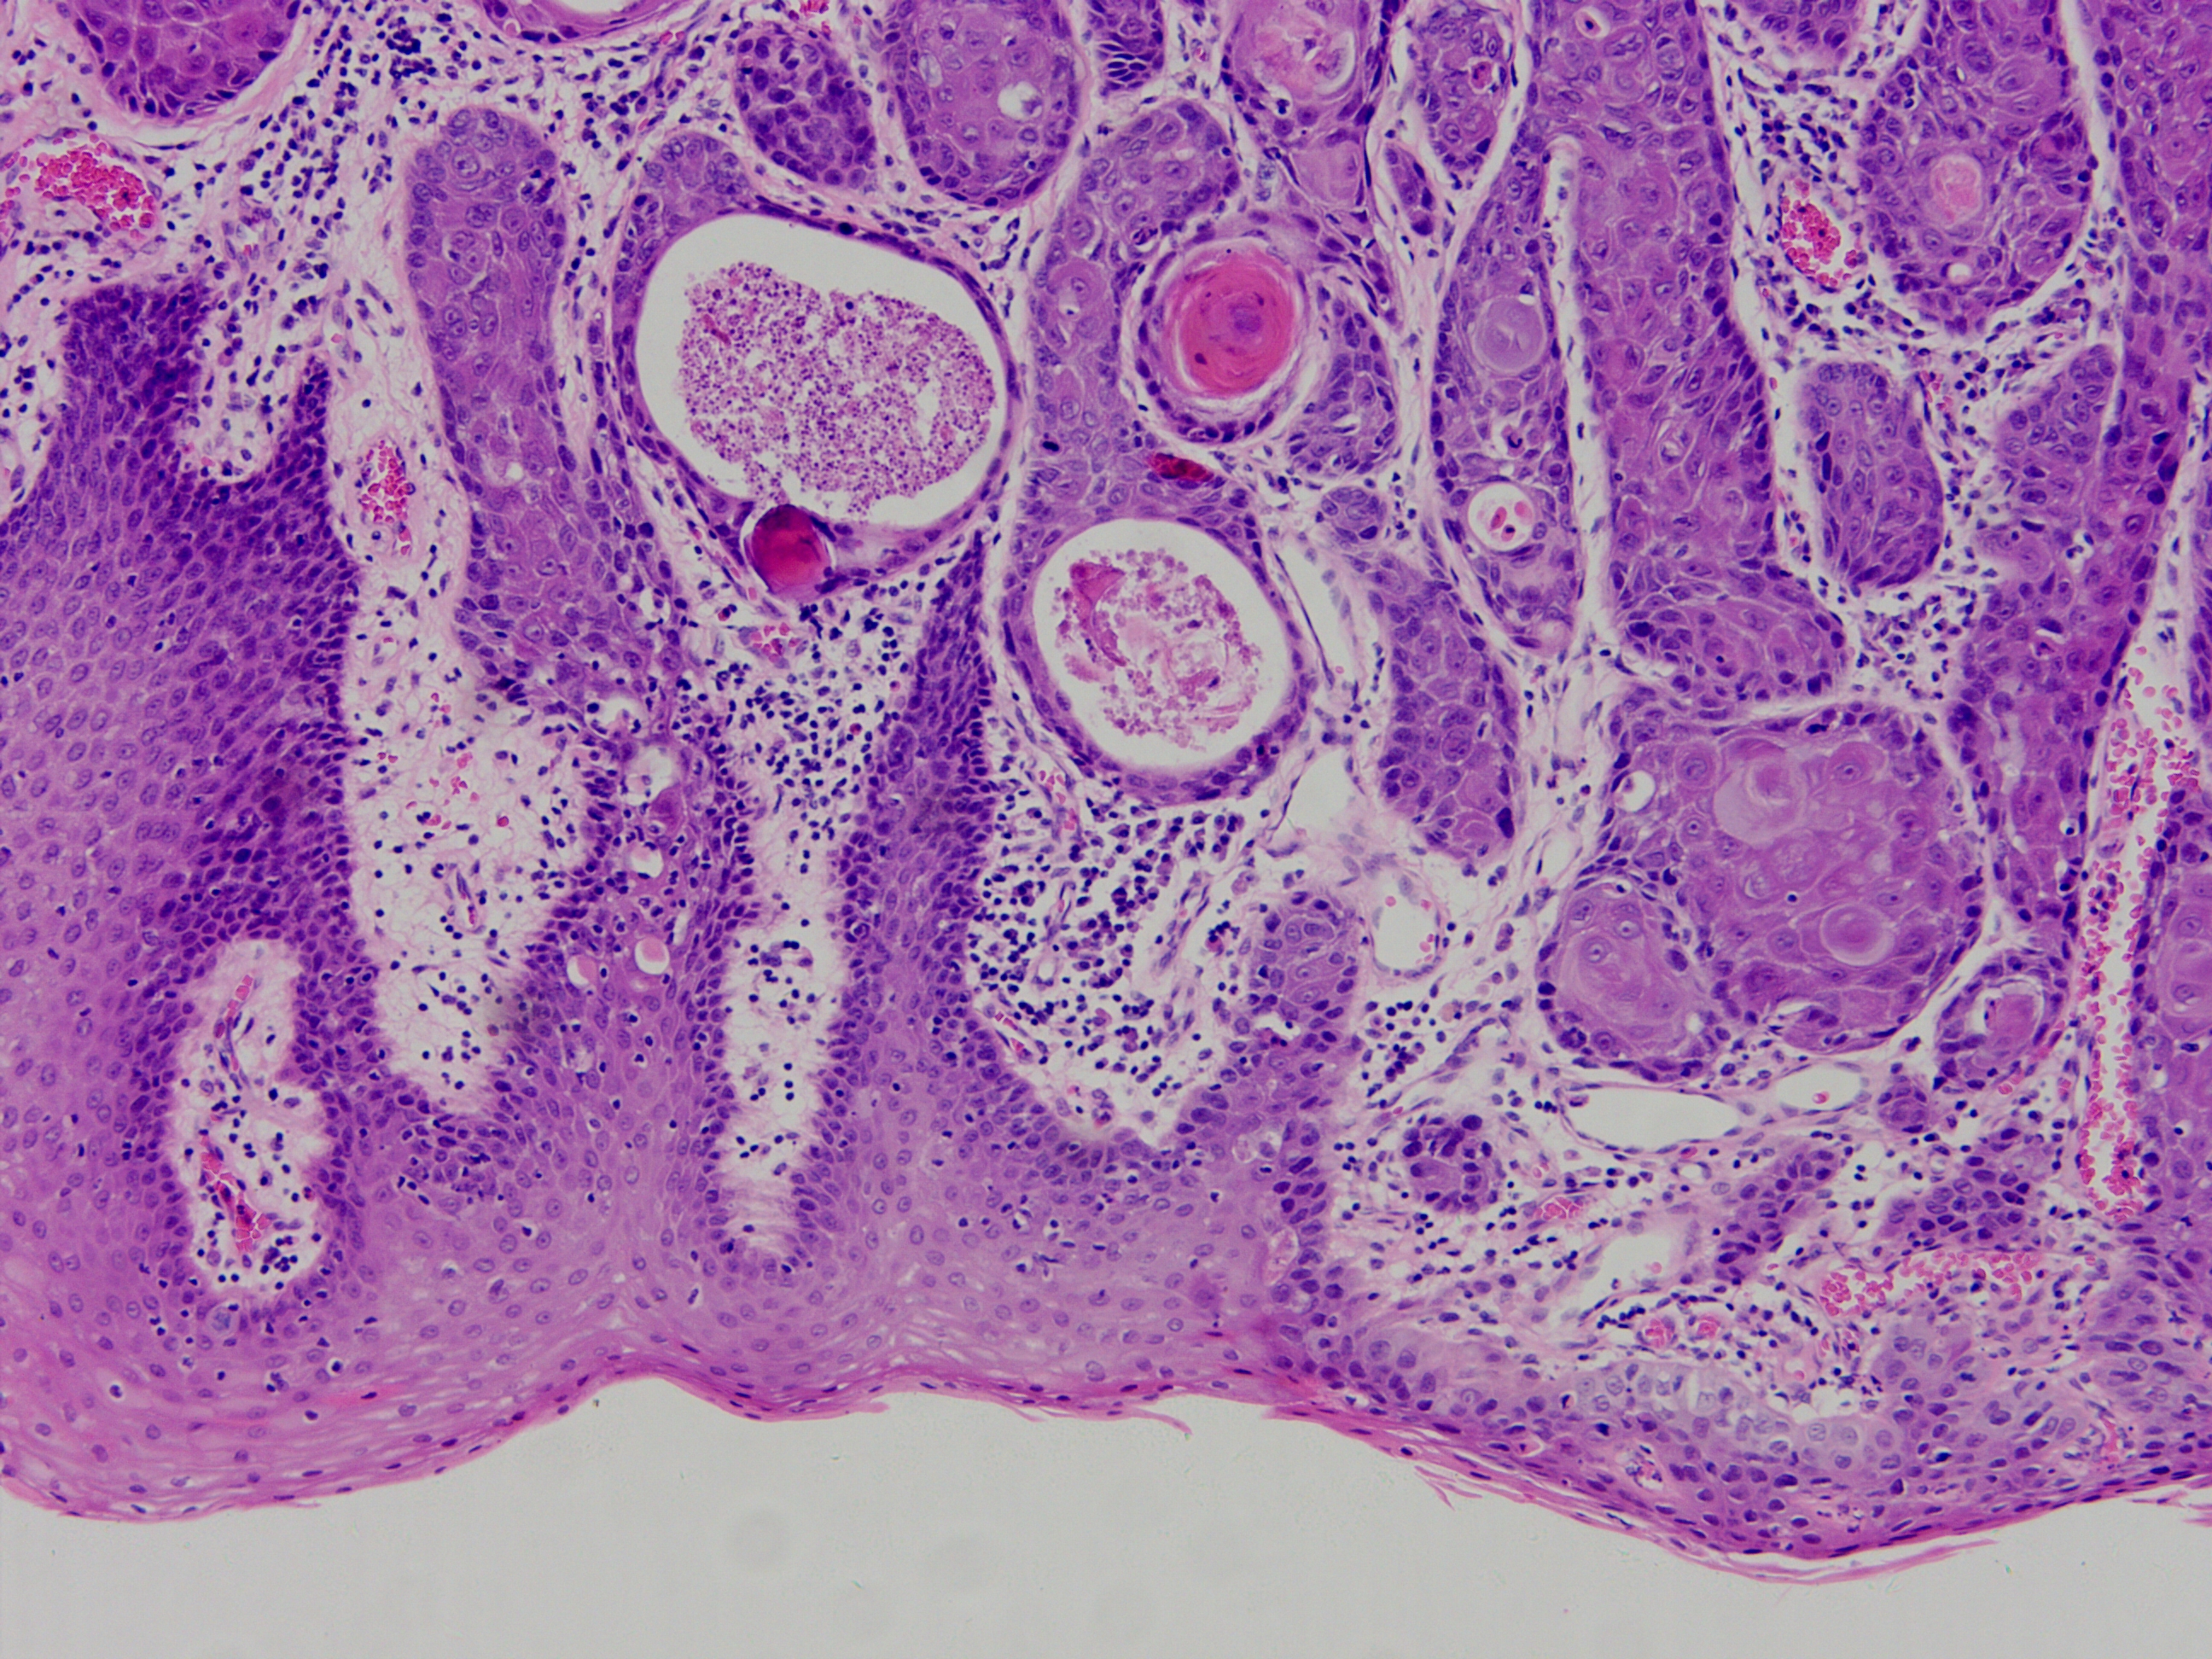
Image 1: H&E stain, ×100.
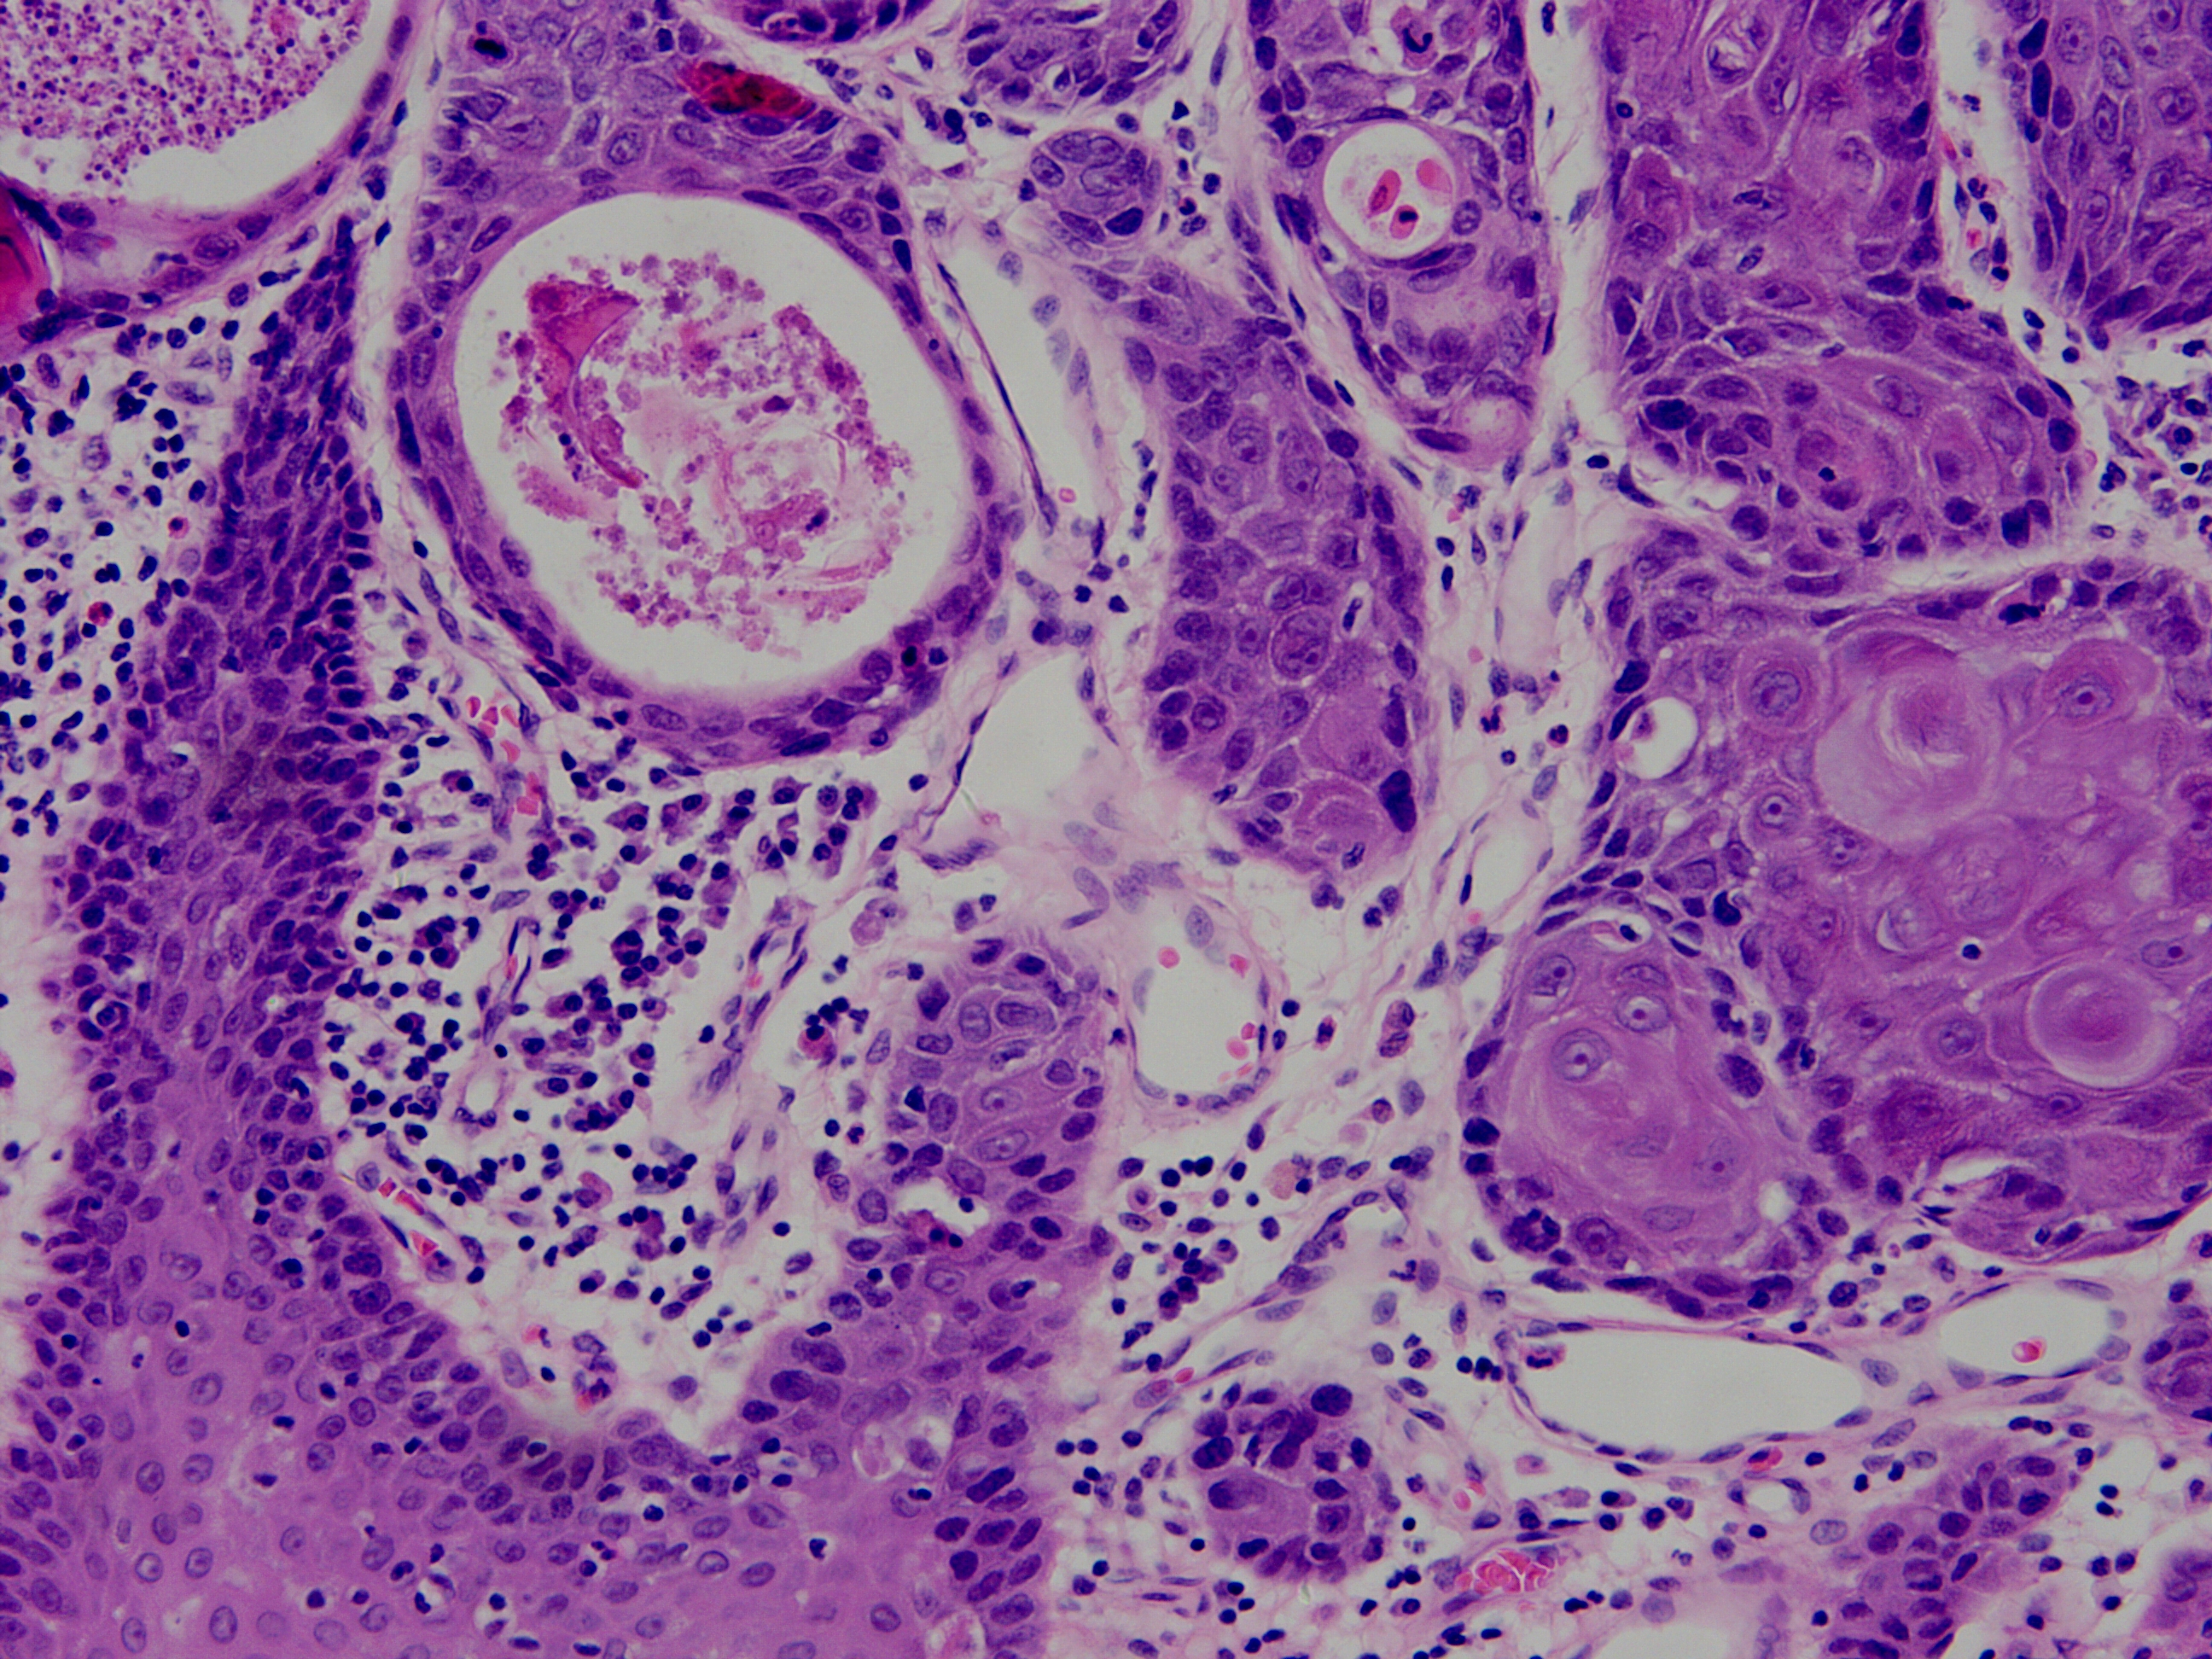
Image 2: H&E stain, ×200.
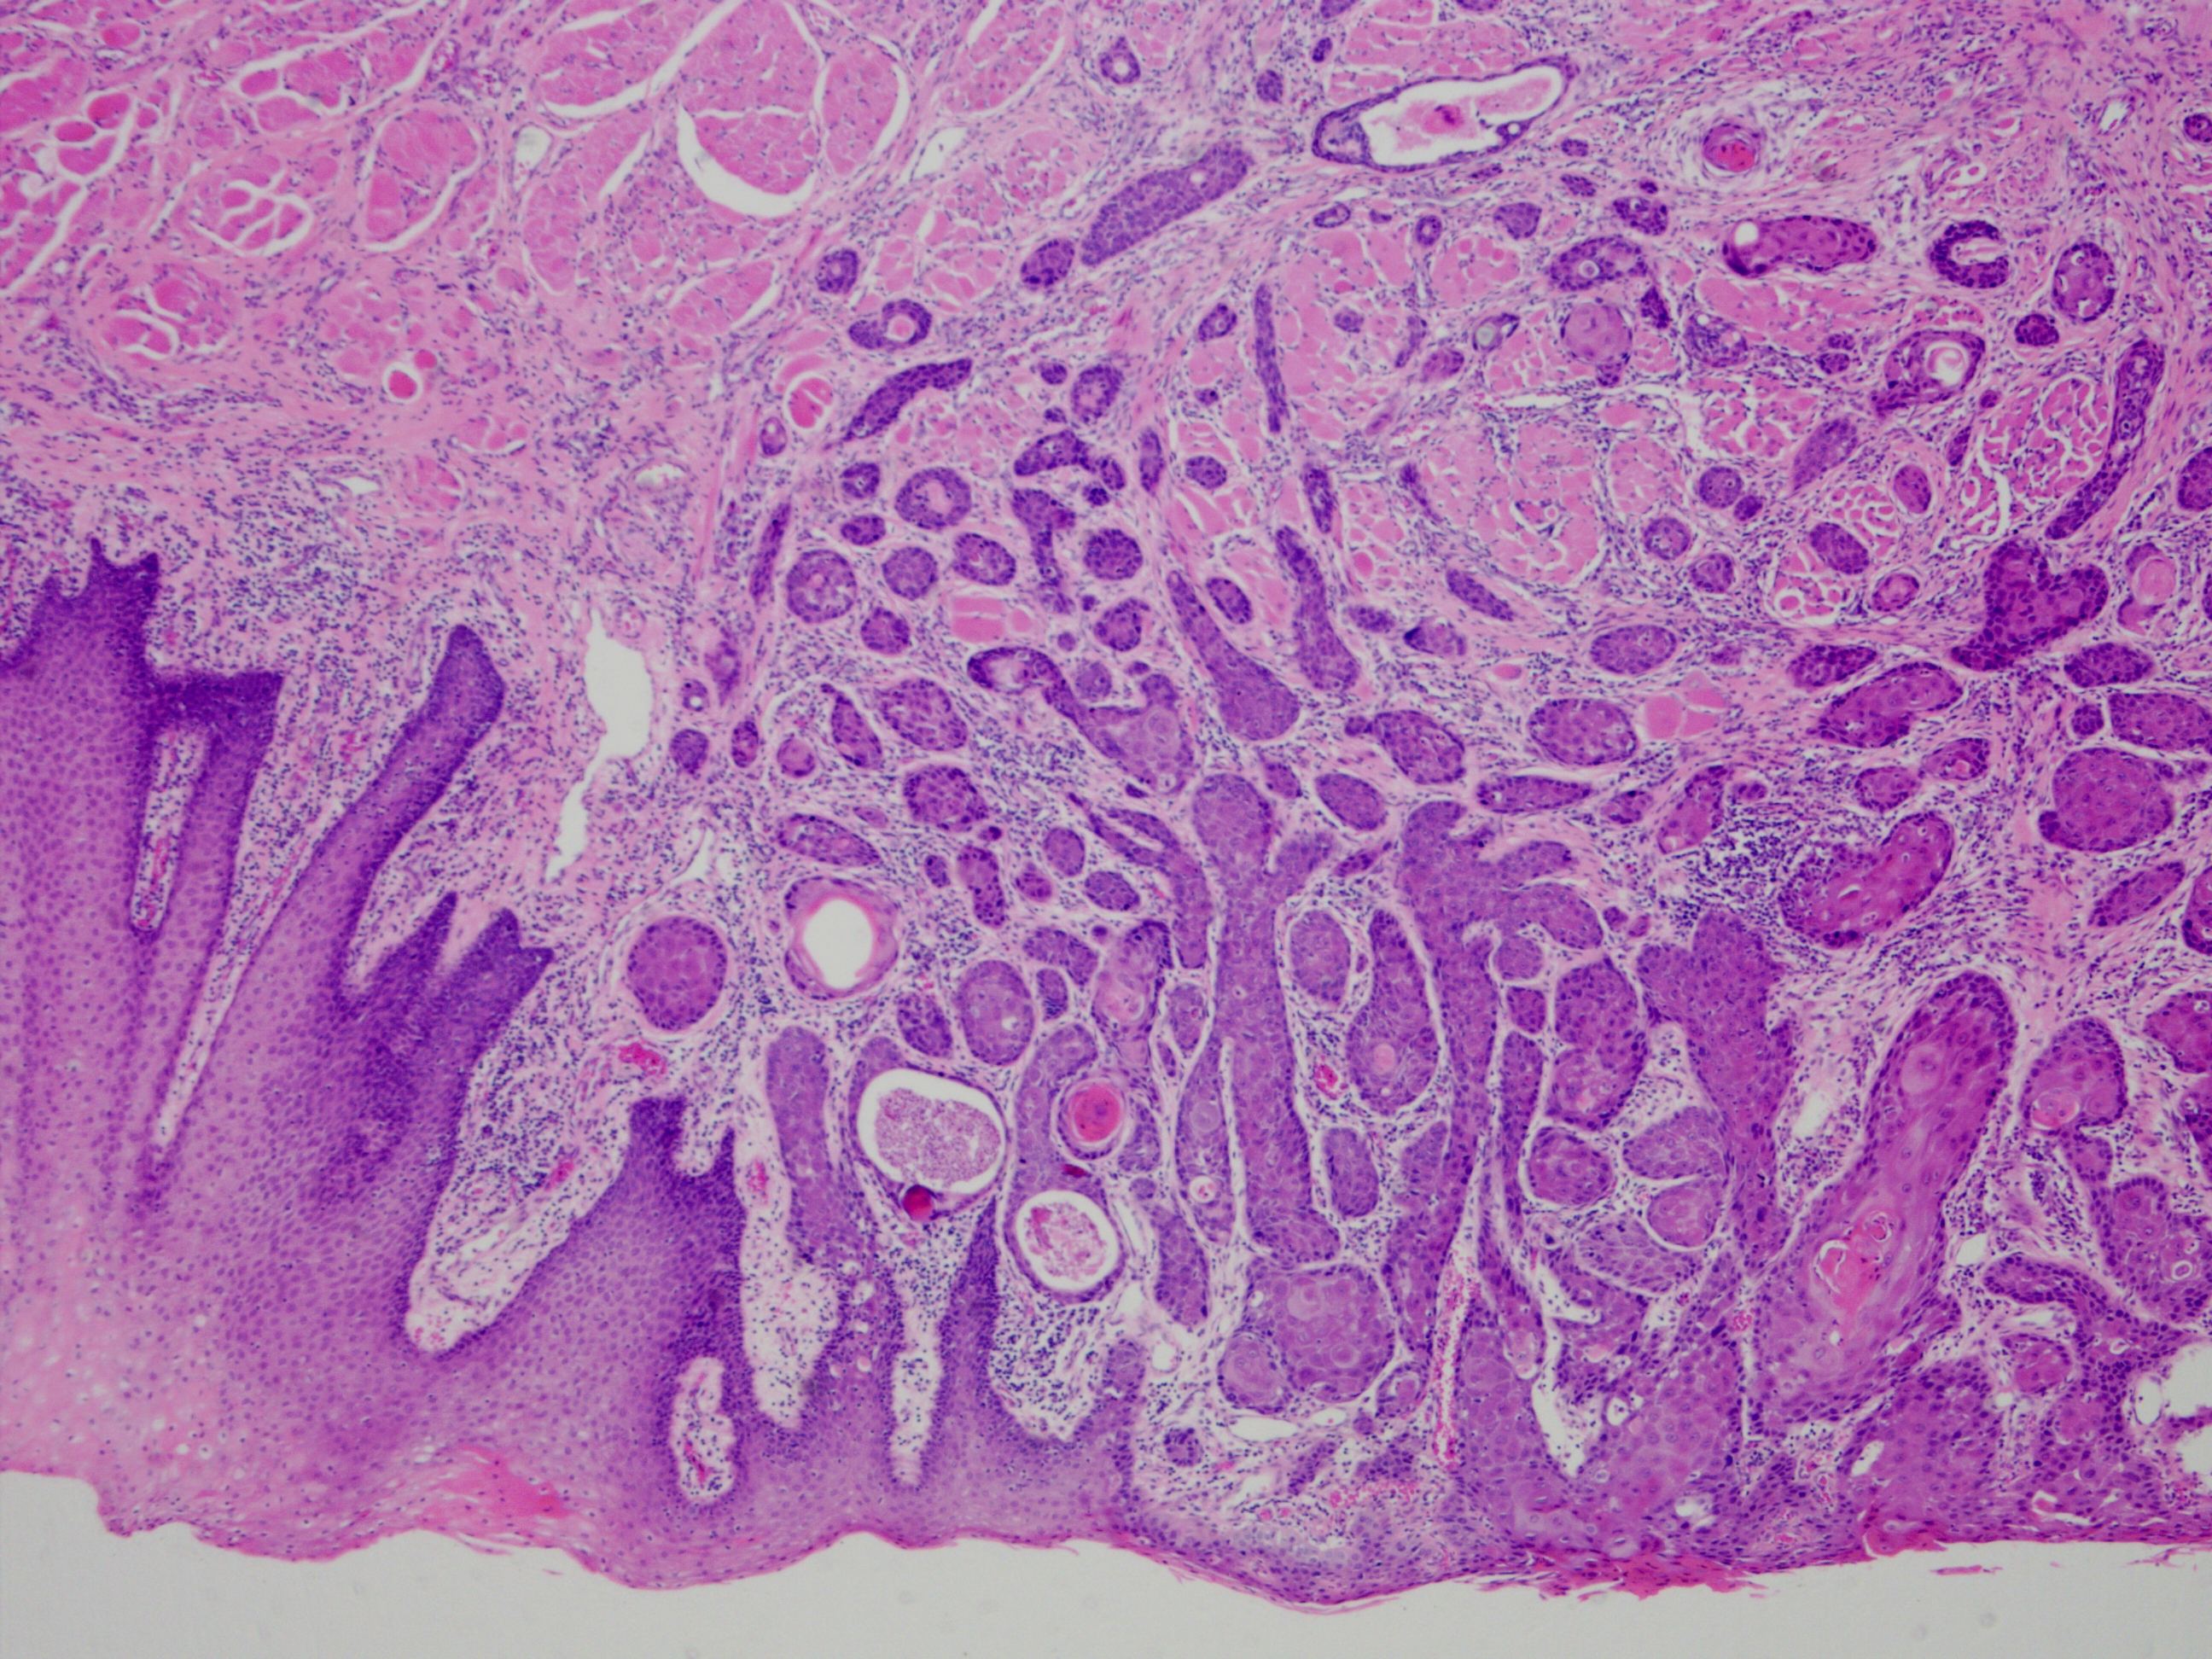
Image 3: H&E stain, ×40.
H&E section from the tongue showing the lesion.
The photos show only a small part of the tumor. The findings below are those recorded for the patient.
The patient's tumor was reported as moderately differentiated squamous cell carcinoma of the tongue. The record shows no intravascular tumor emboli, perineural invasion (PNI) or lymph node metastasis. The record gives the surgical margin as clear of tumor.